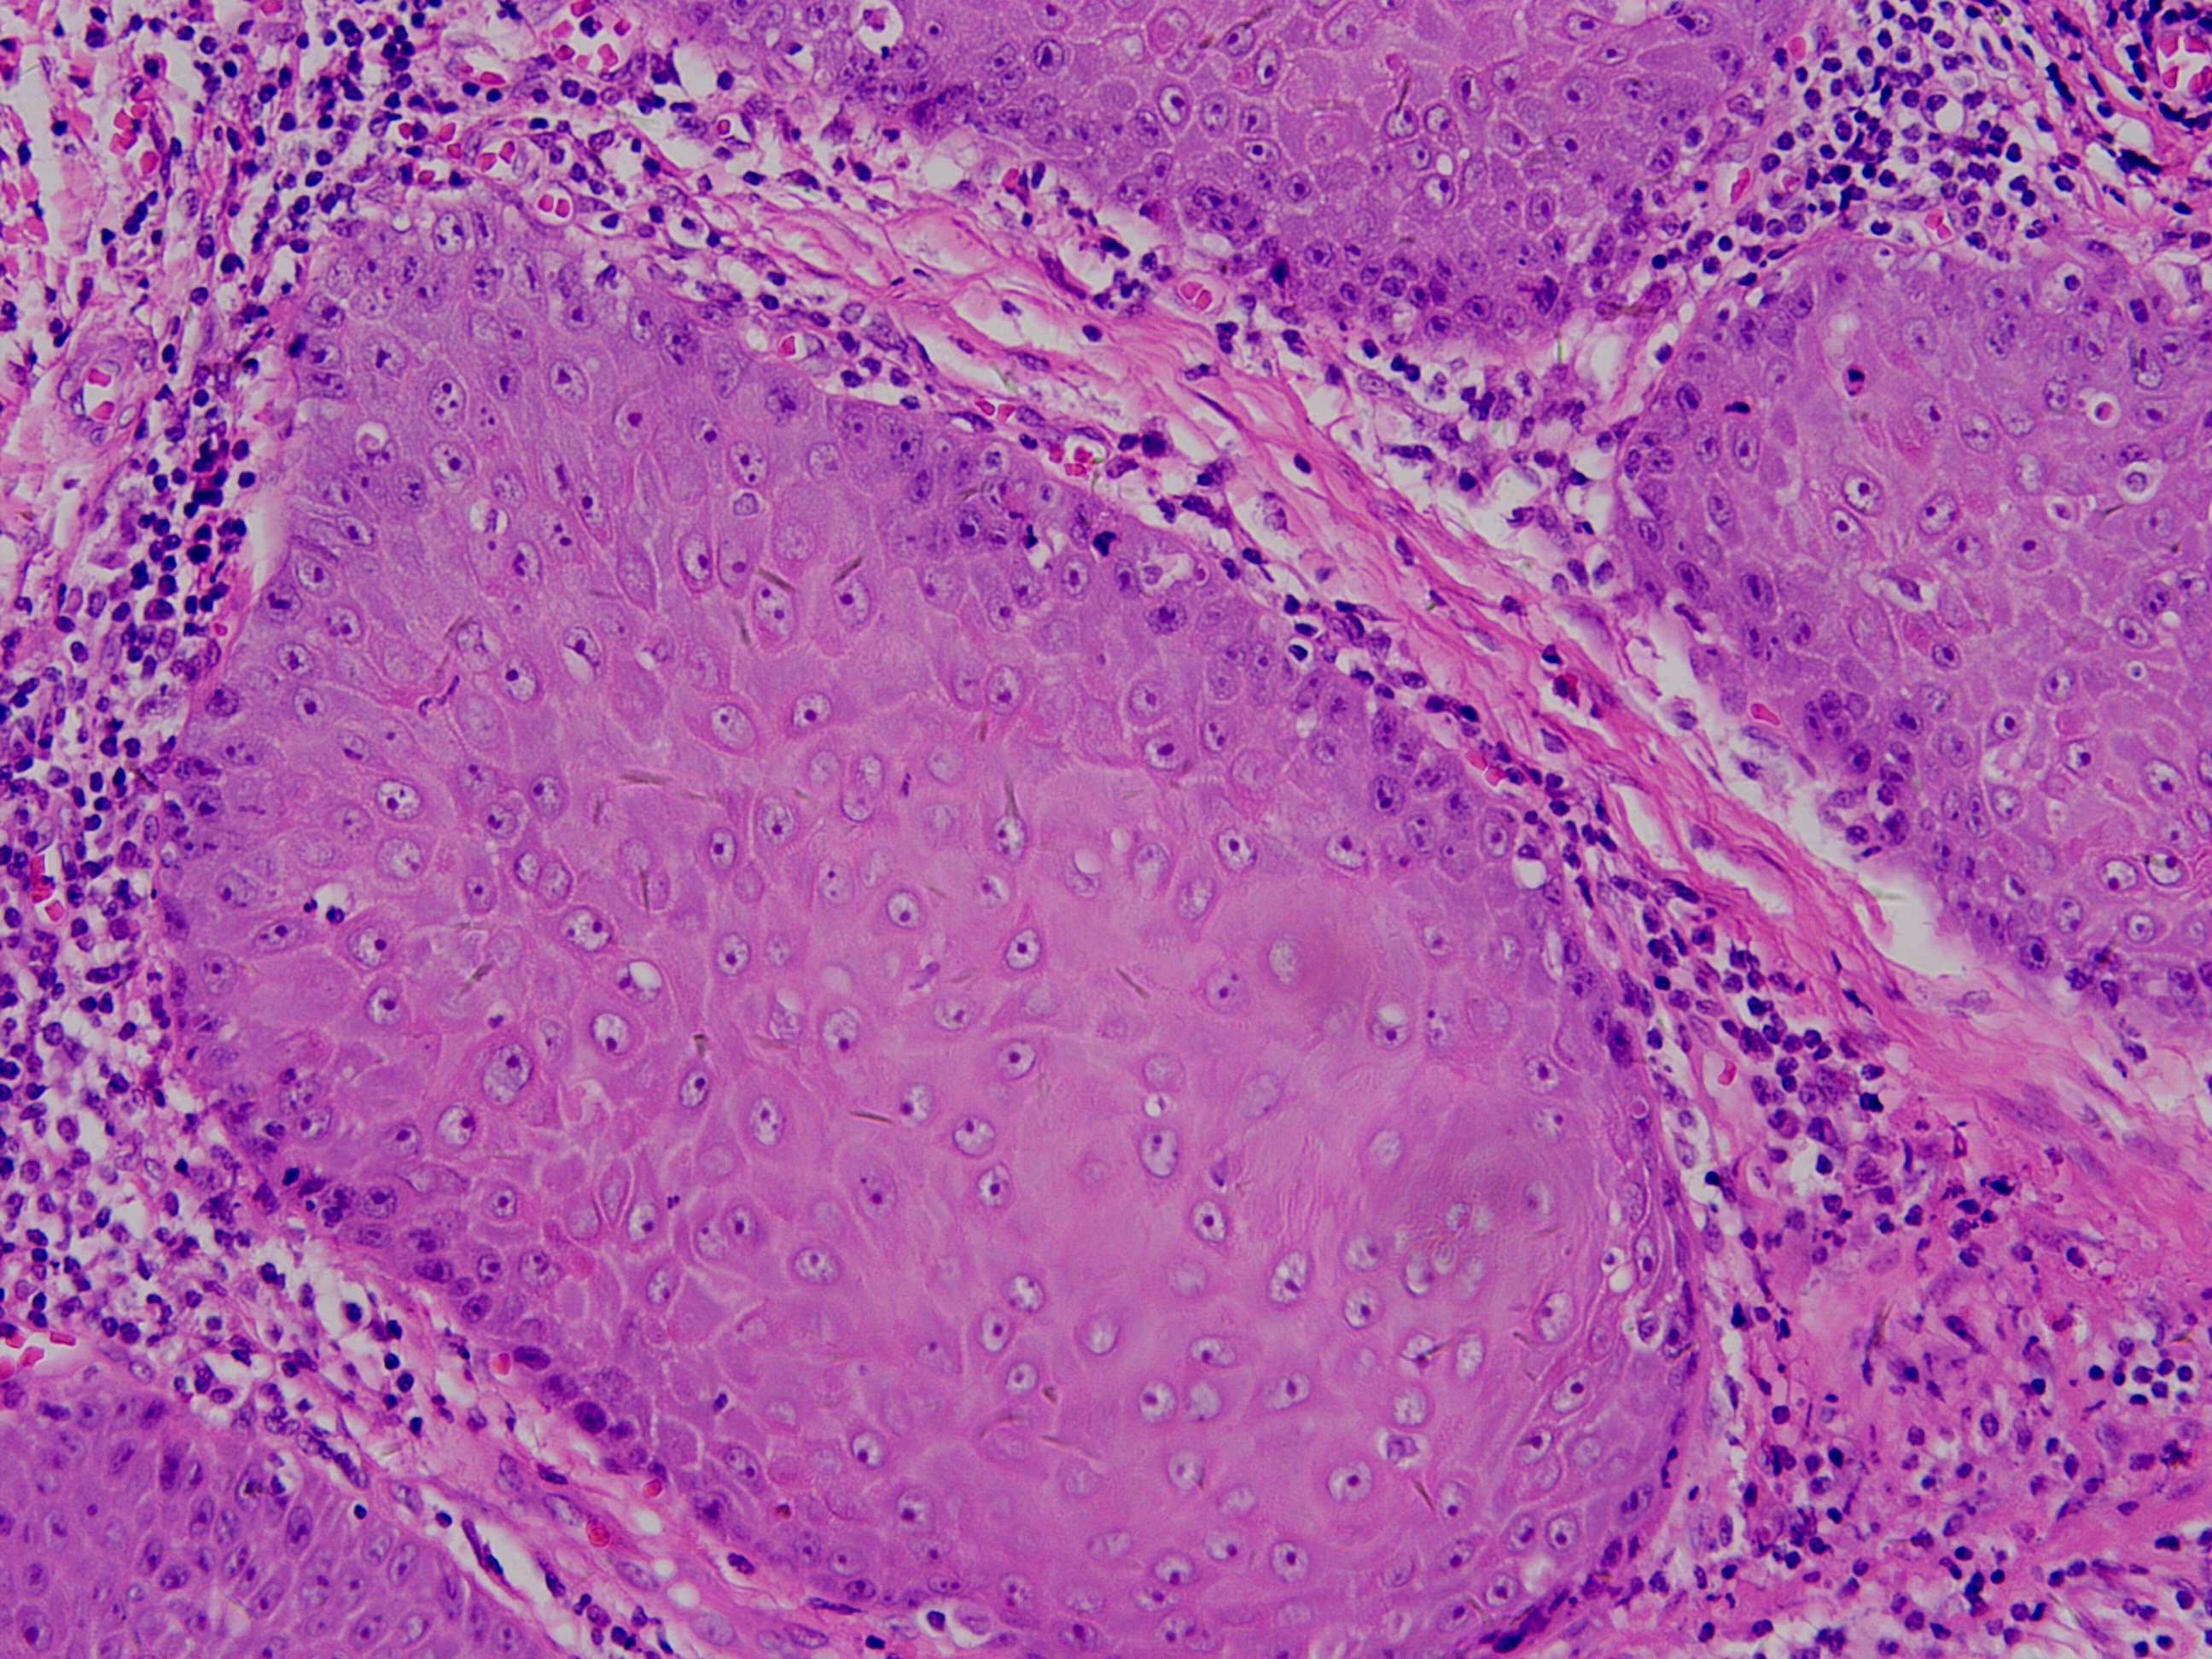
(H&E, original magnification x200)
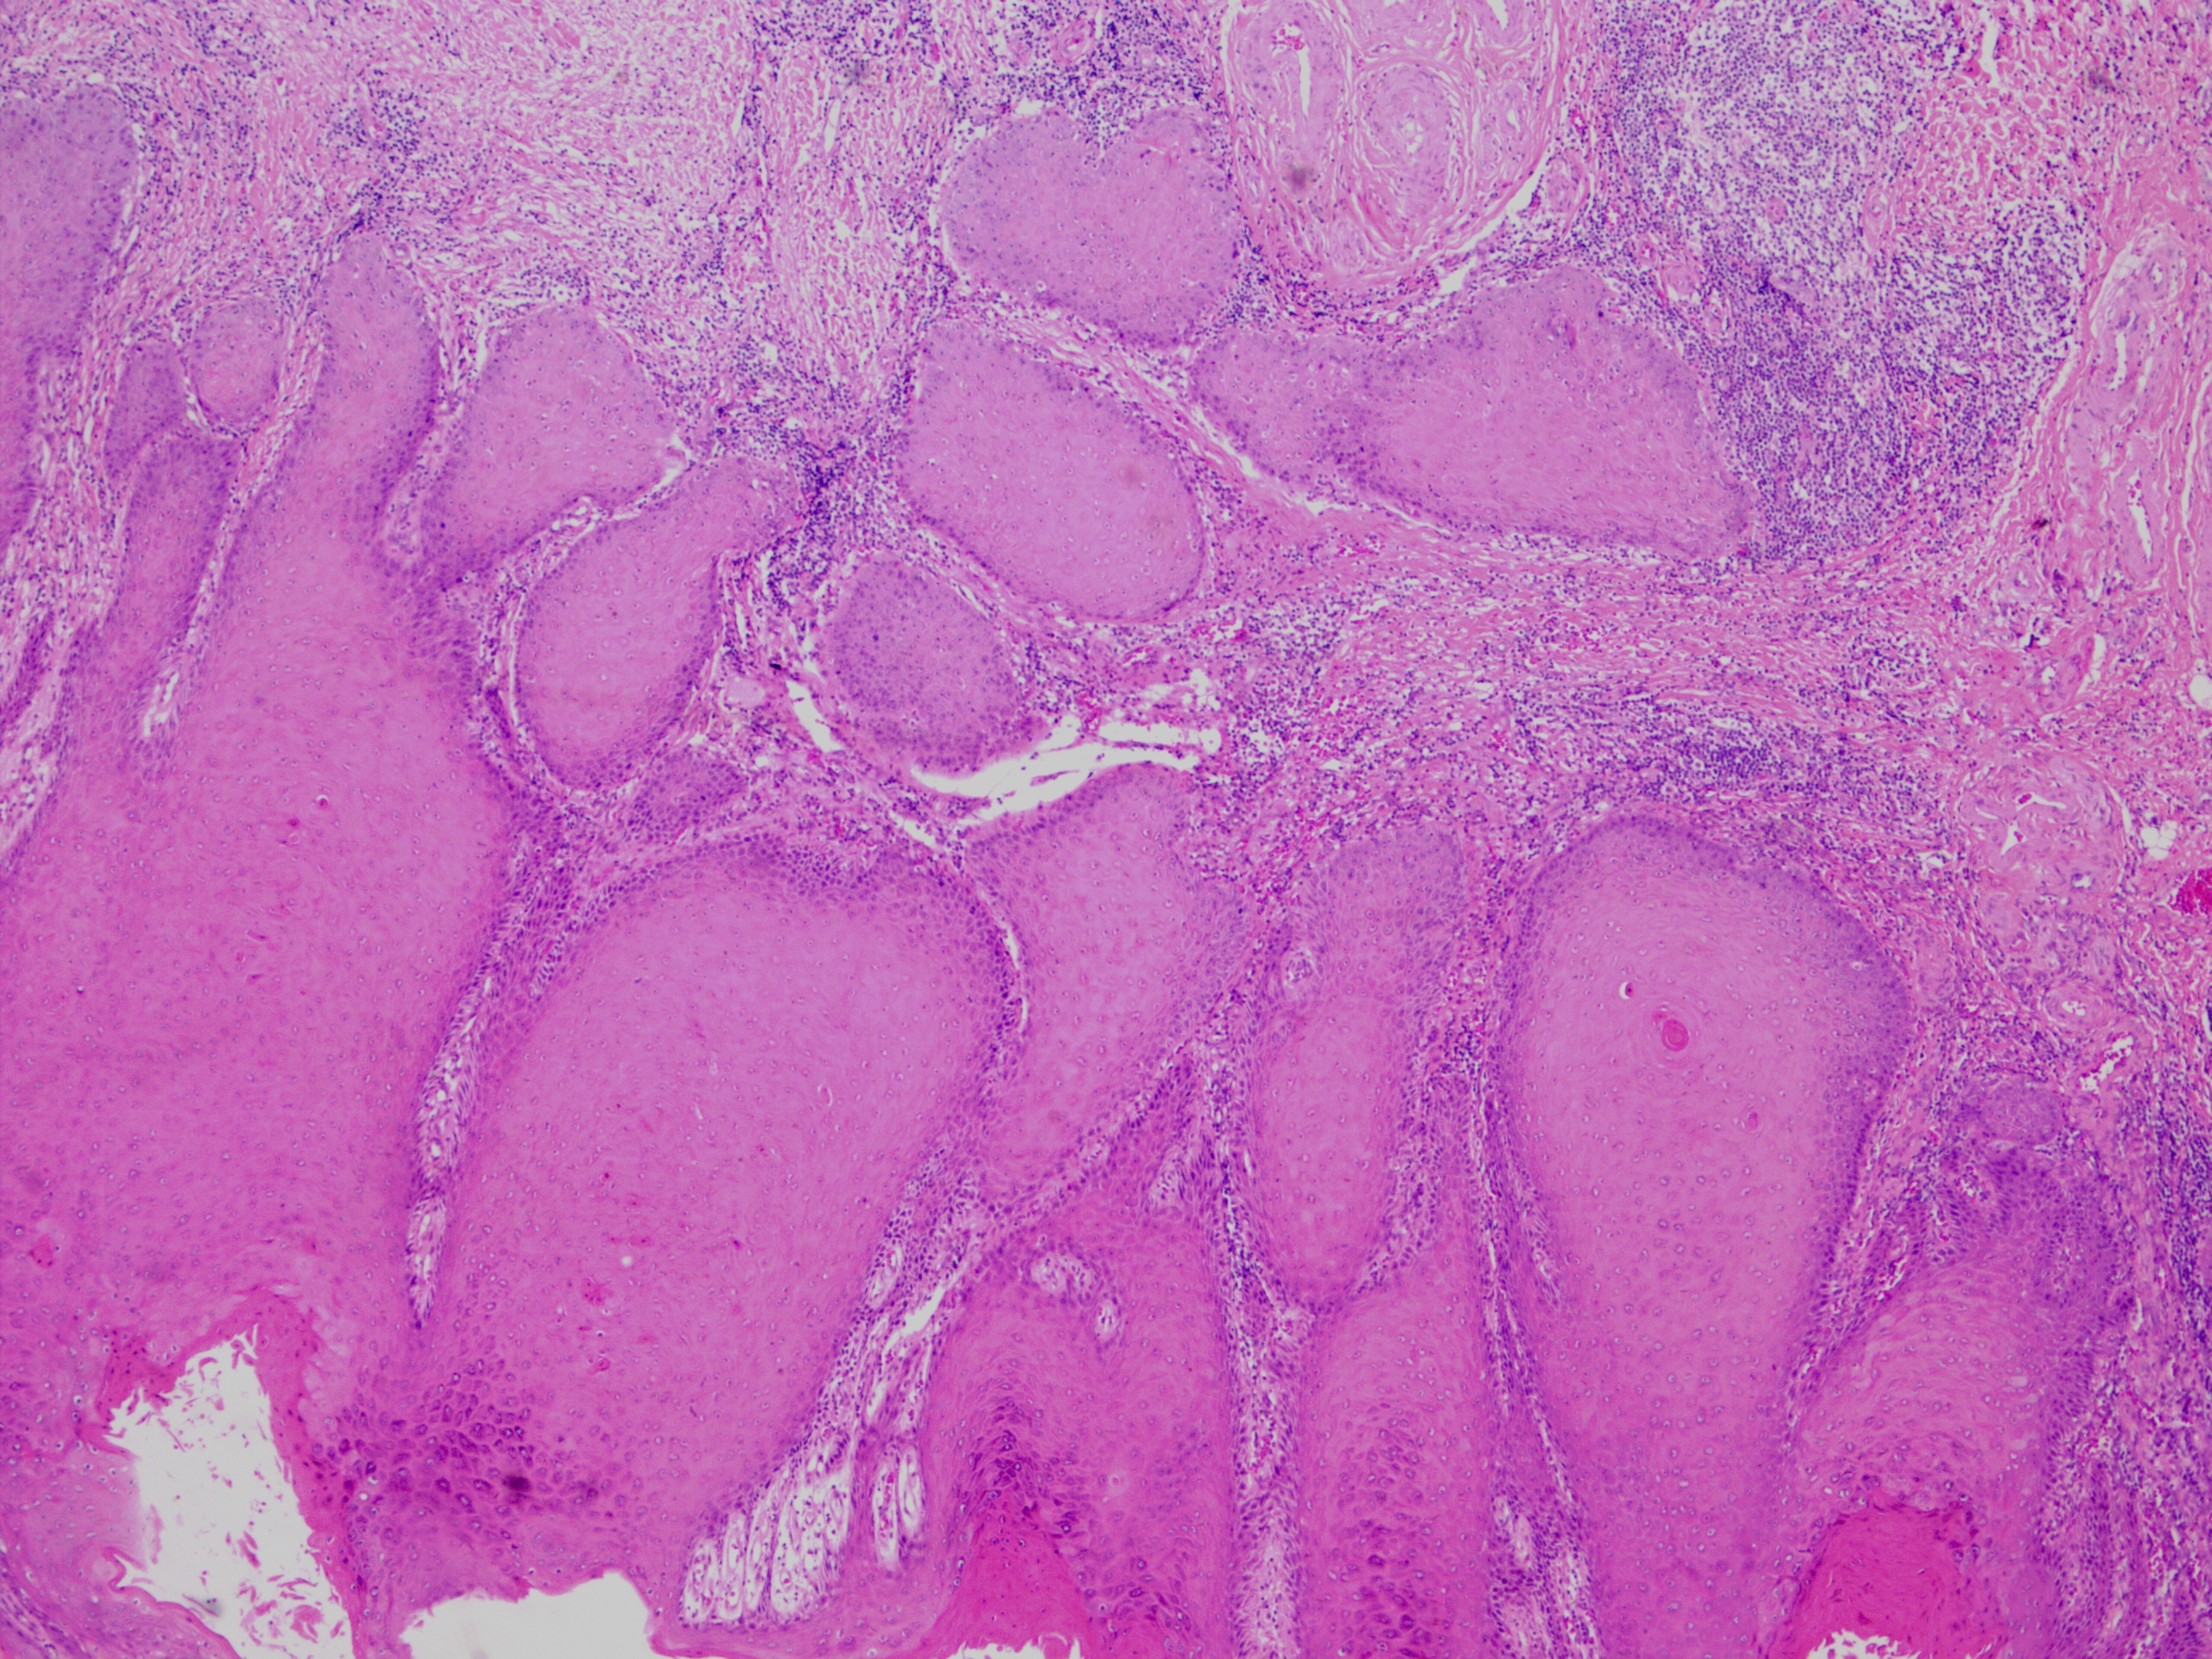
(H&E, original magnification x40)
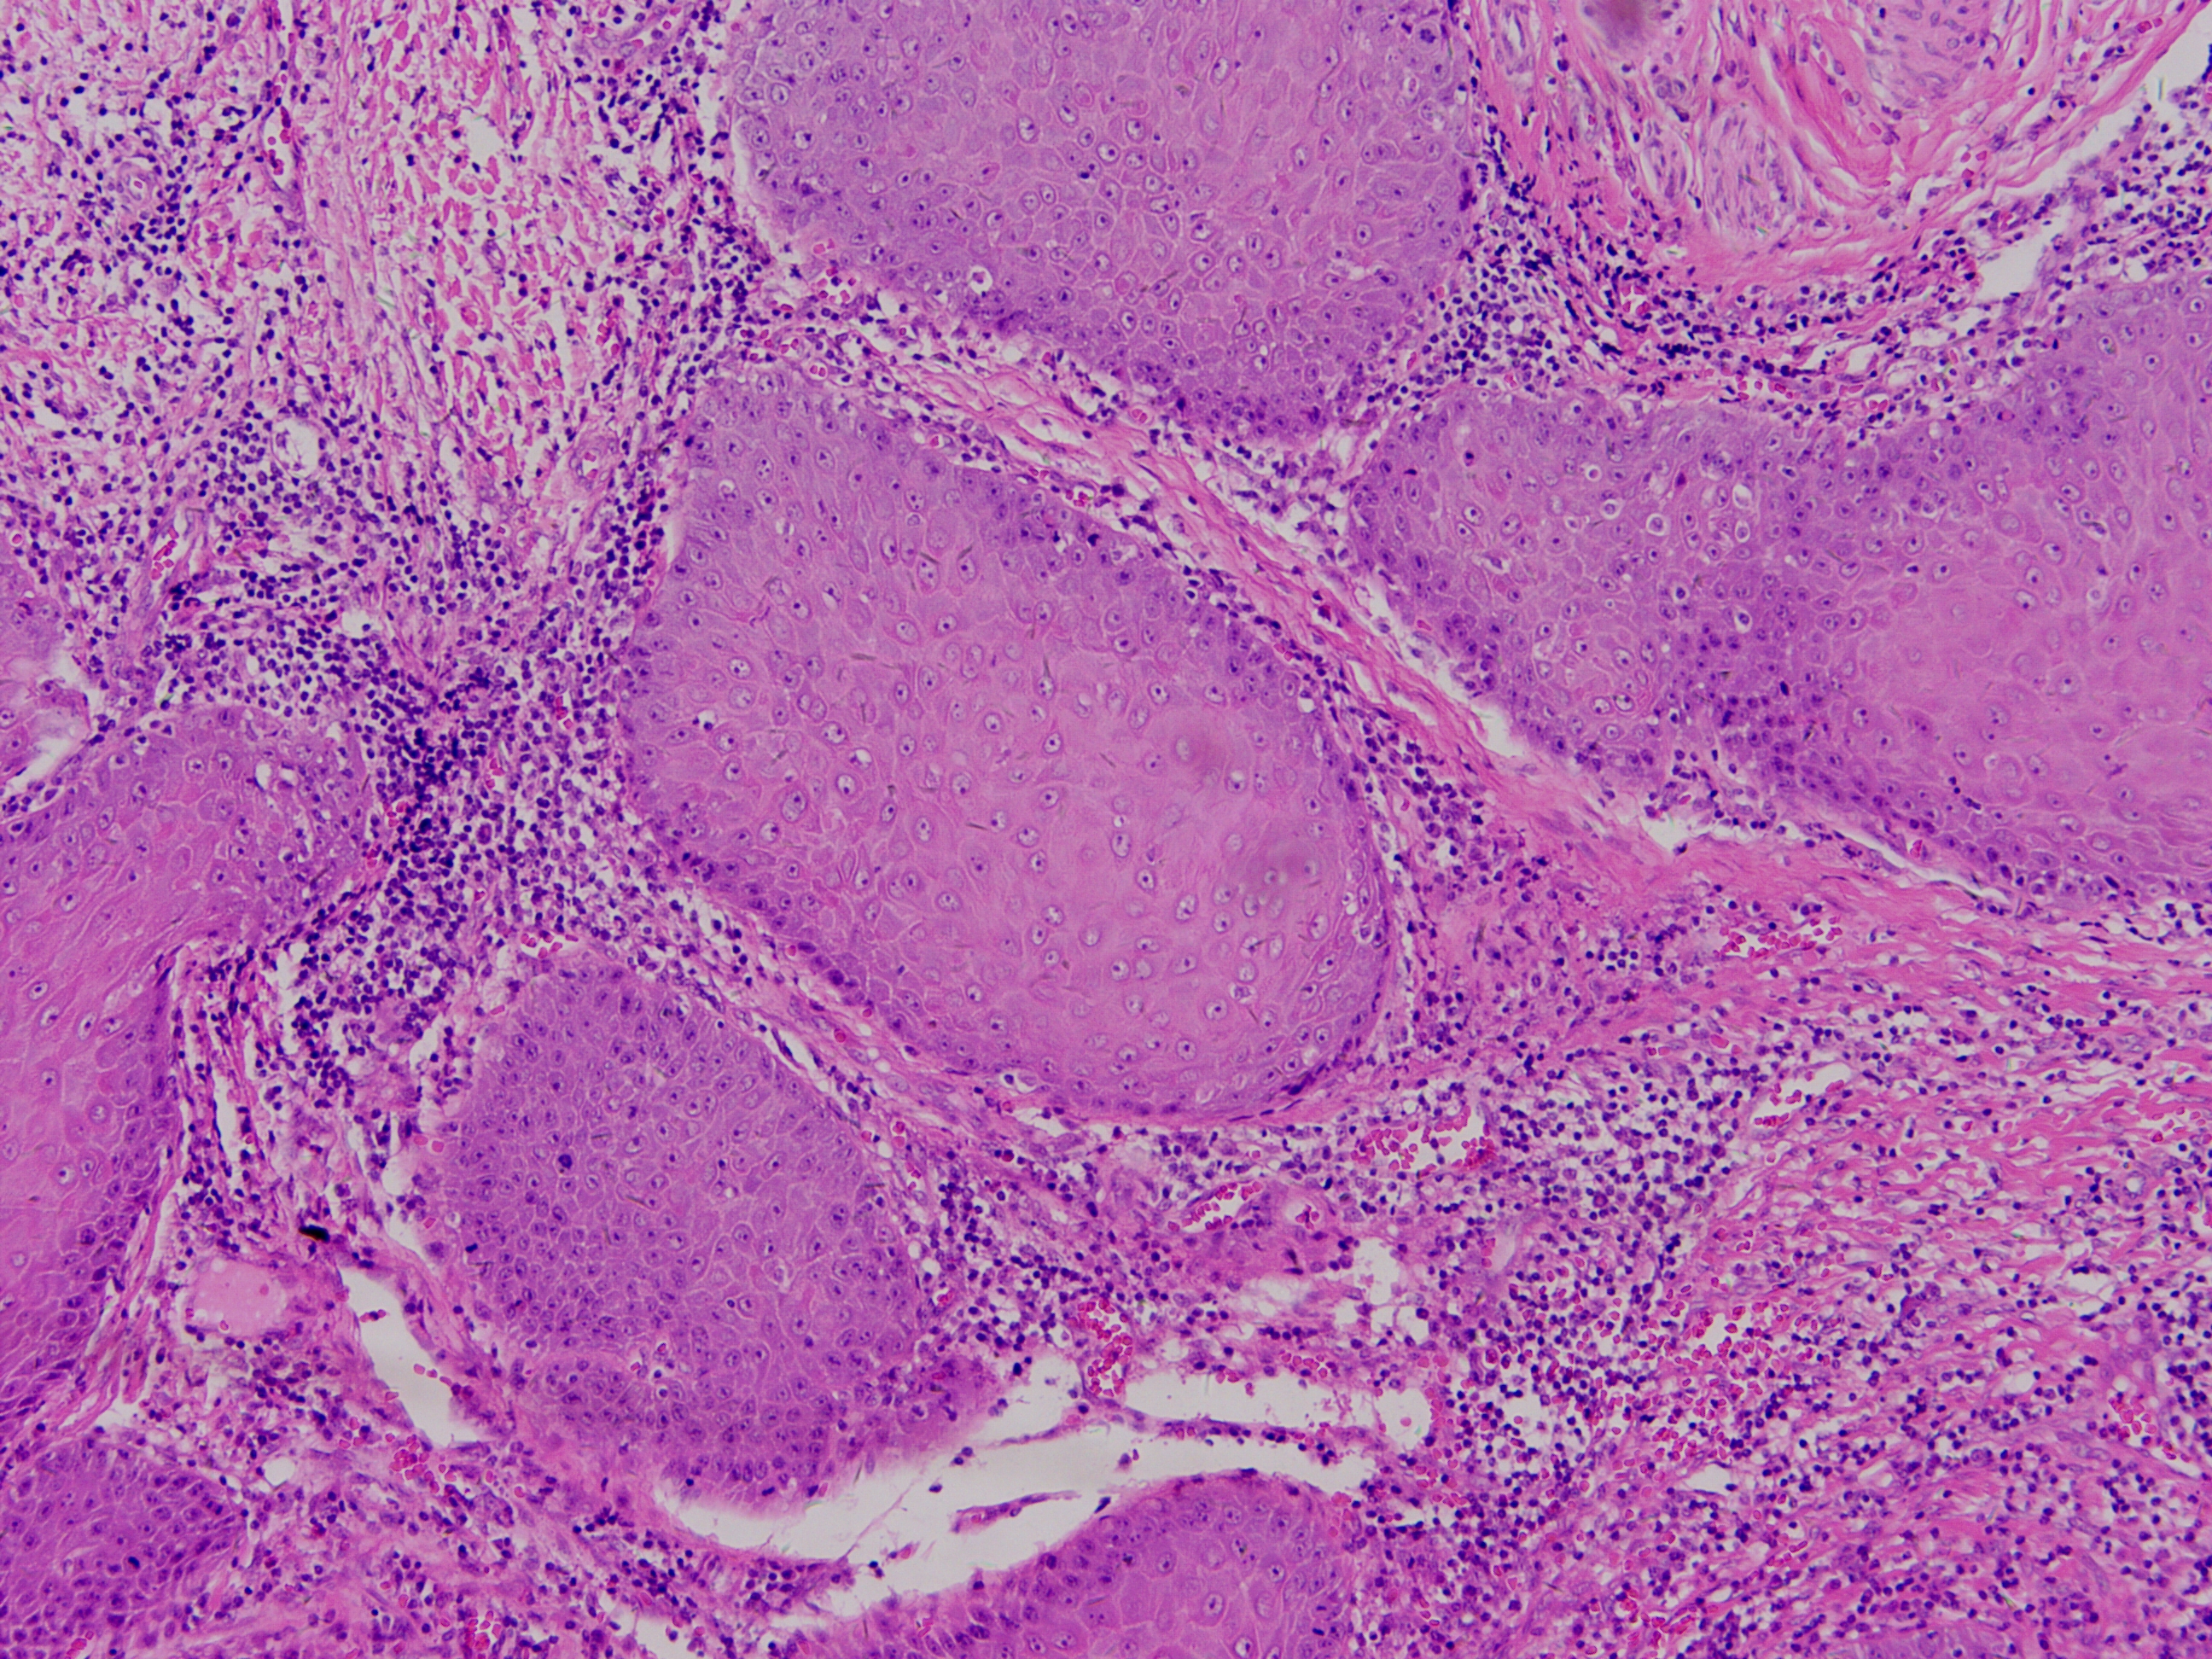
(H&E, original magnification x100)
Three microscope photos: a lesion removed from the inner cheek, stained with H&E, showing the center of the lesion.
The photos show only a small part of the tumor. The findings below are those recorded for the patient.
Diagnosis: oral squamous cell carcinoma
Tumor differentiation: well differentiated
Intravascular tumor emboli: none recorded
Perineural invasion: none recorded
Lymph node metastasis: none recorded
Resection margin: negative